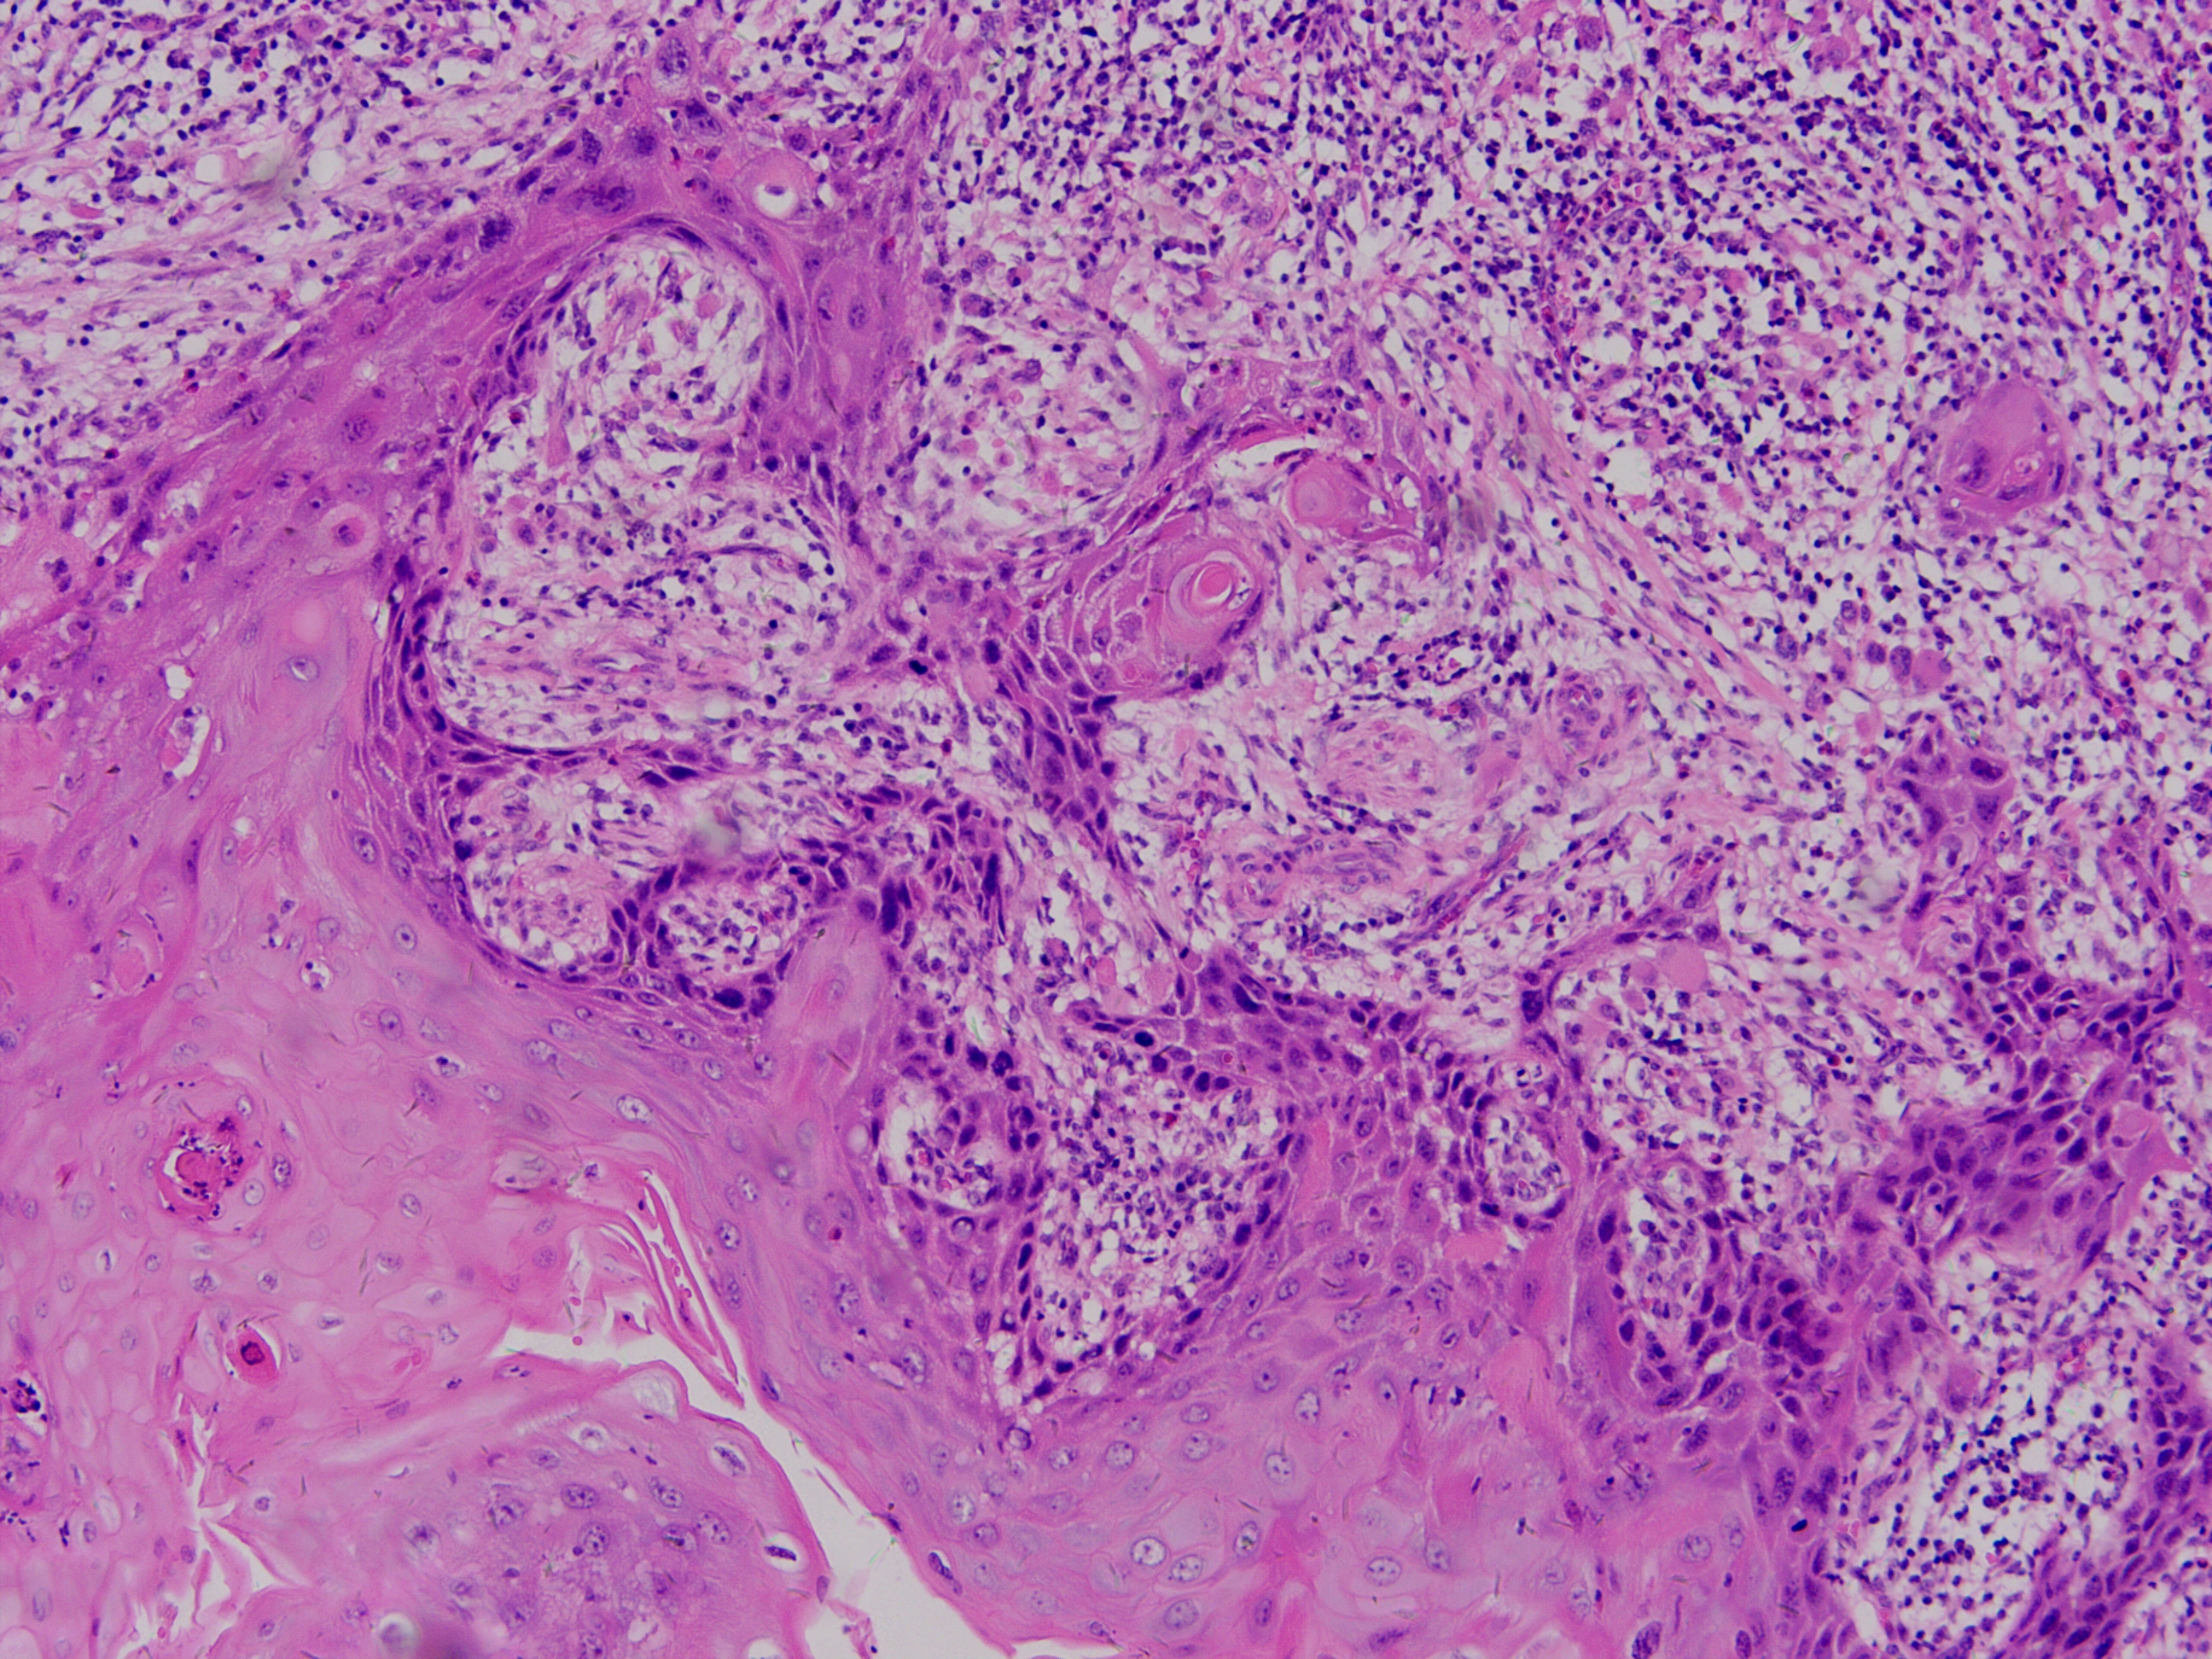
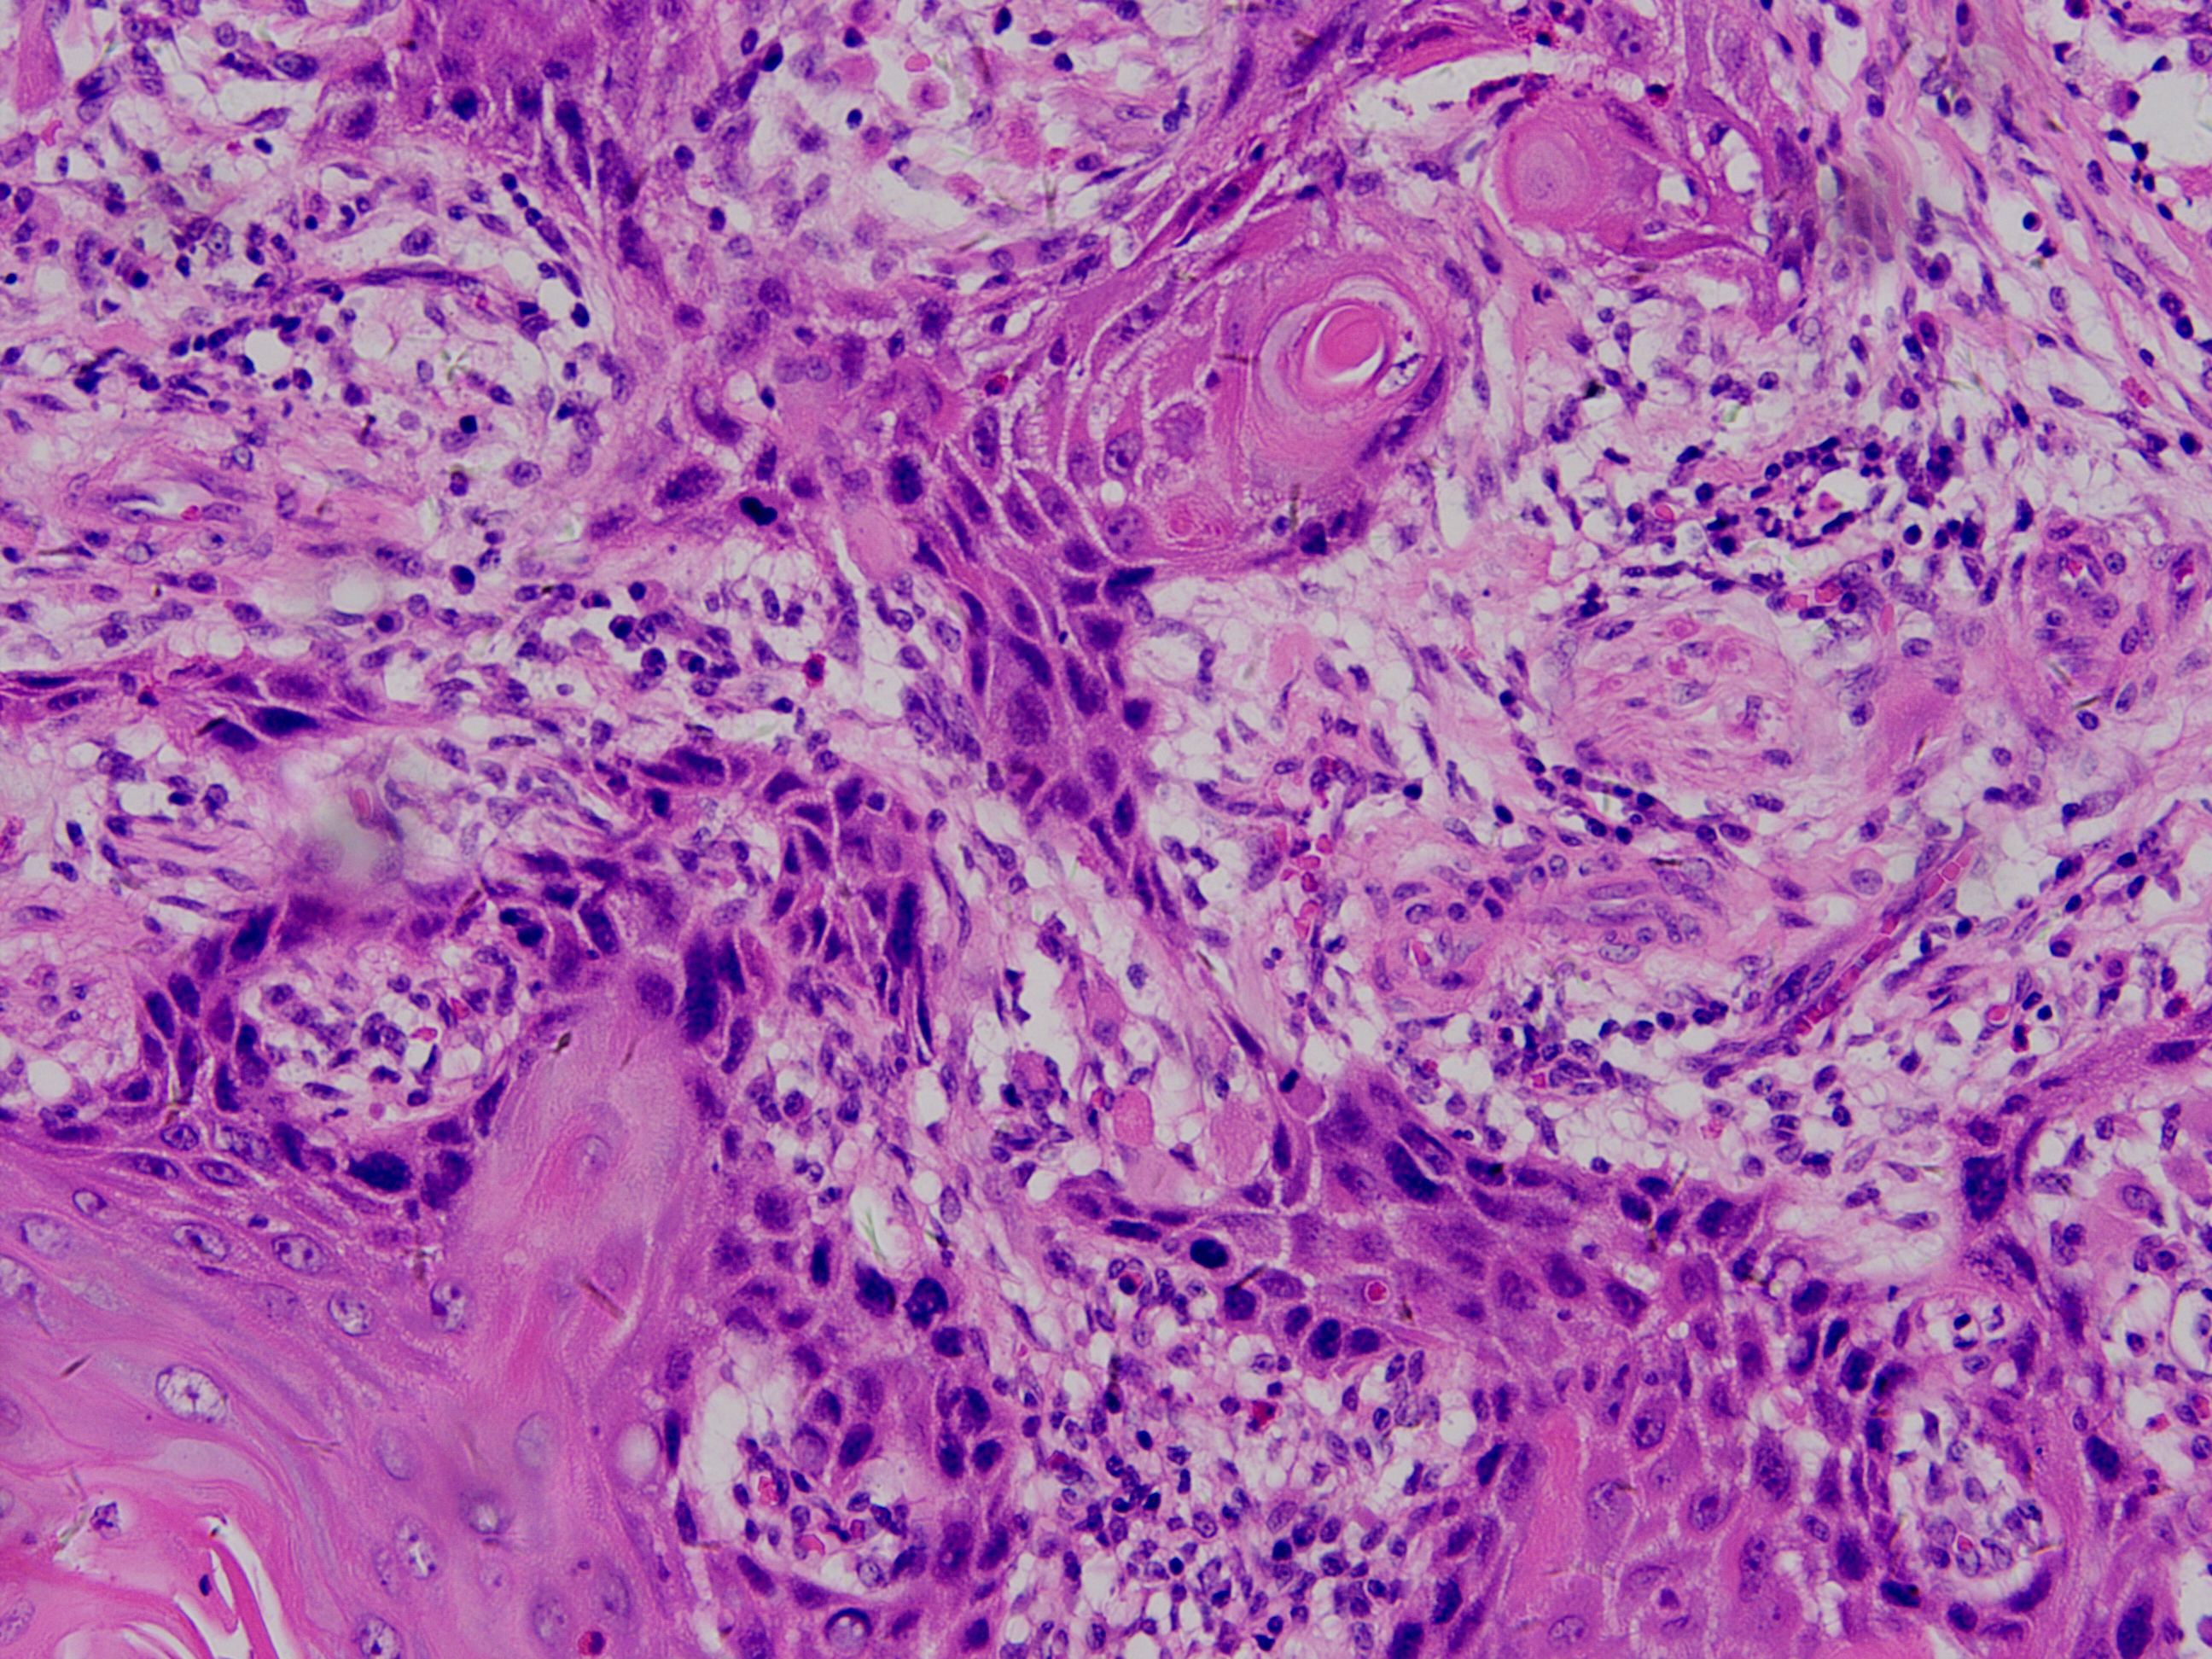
Light microscopy, hematoxylin and eosin stain, tissue from the tongue. In view is the central part of the tumor.
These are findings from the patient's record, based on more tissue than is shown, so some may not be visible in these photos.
The patient's tumor was reported as well differentiated oral squamous cell carcinoma. The record shows no perineural invasion, vascular invasion or metastasis to head and neck lymph nodes. The resection margin was recorded as clear of tumor.